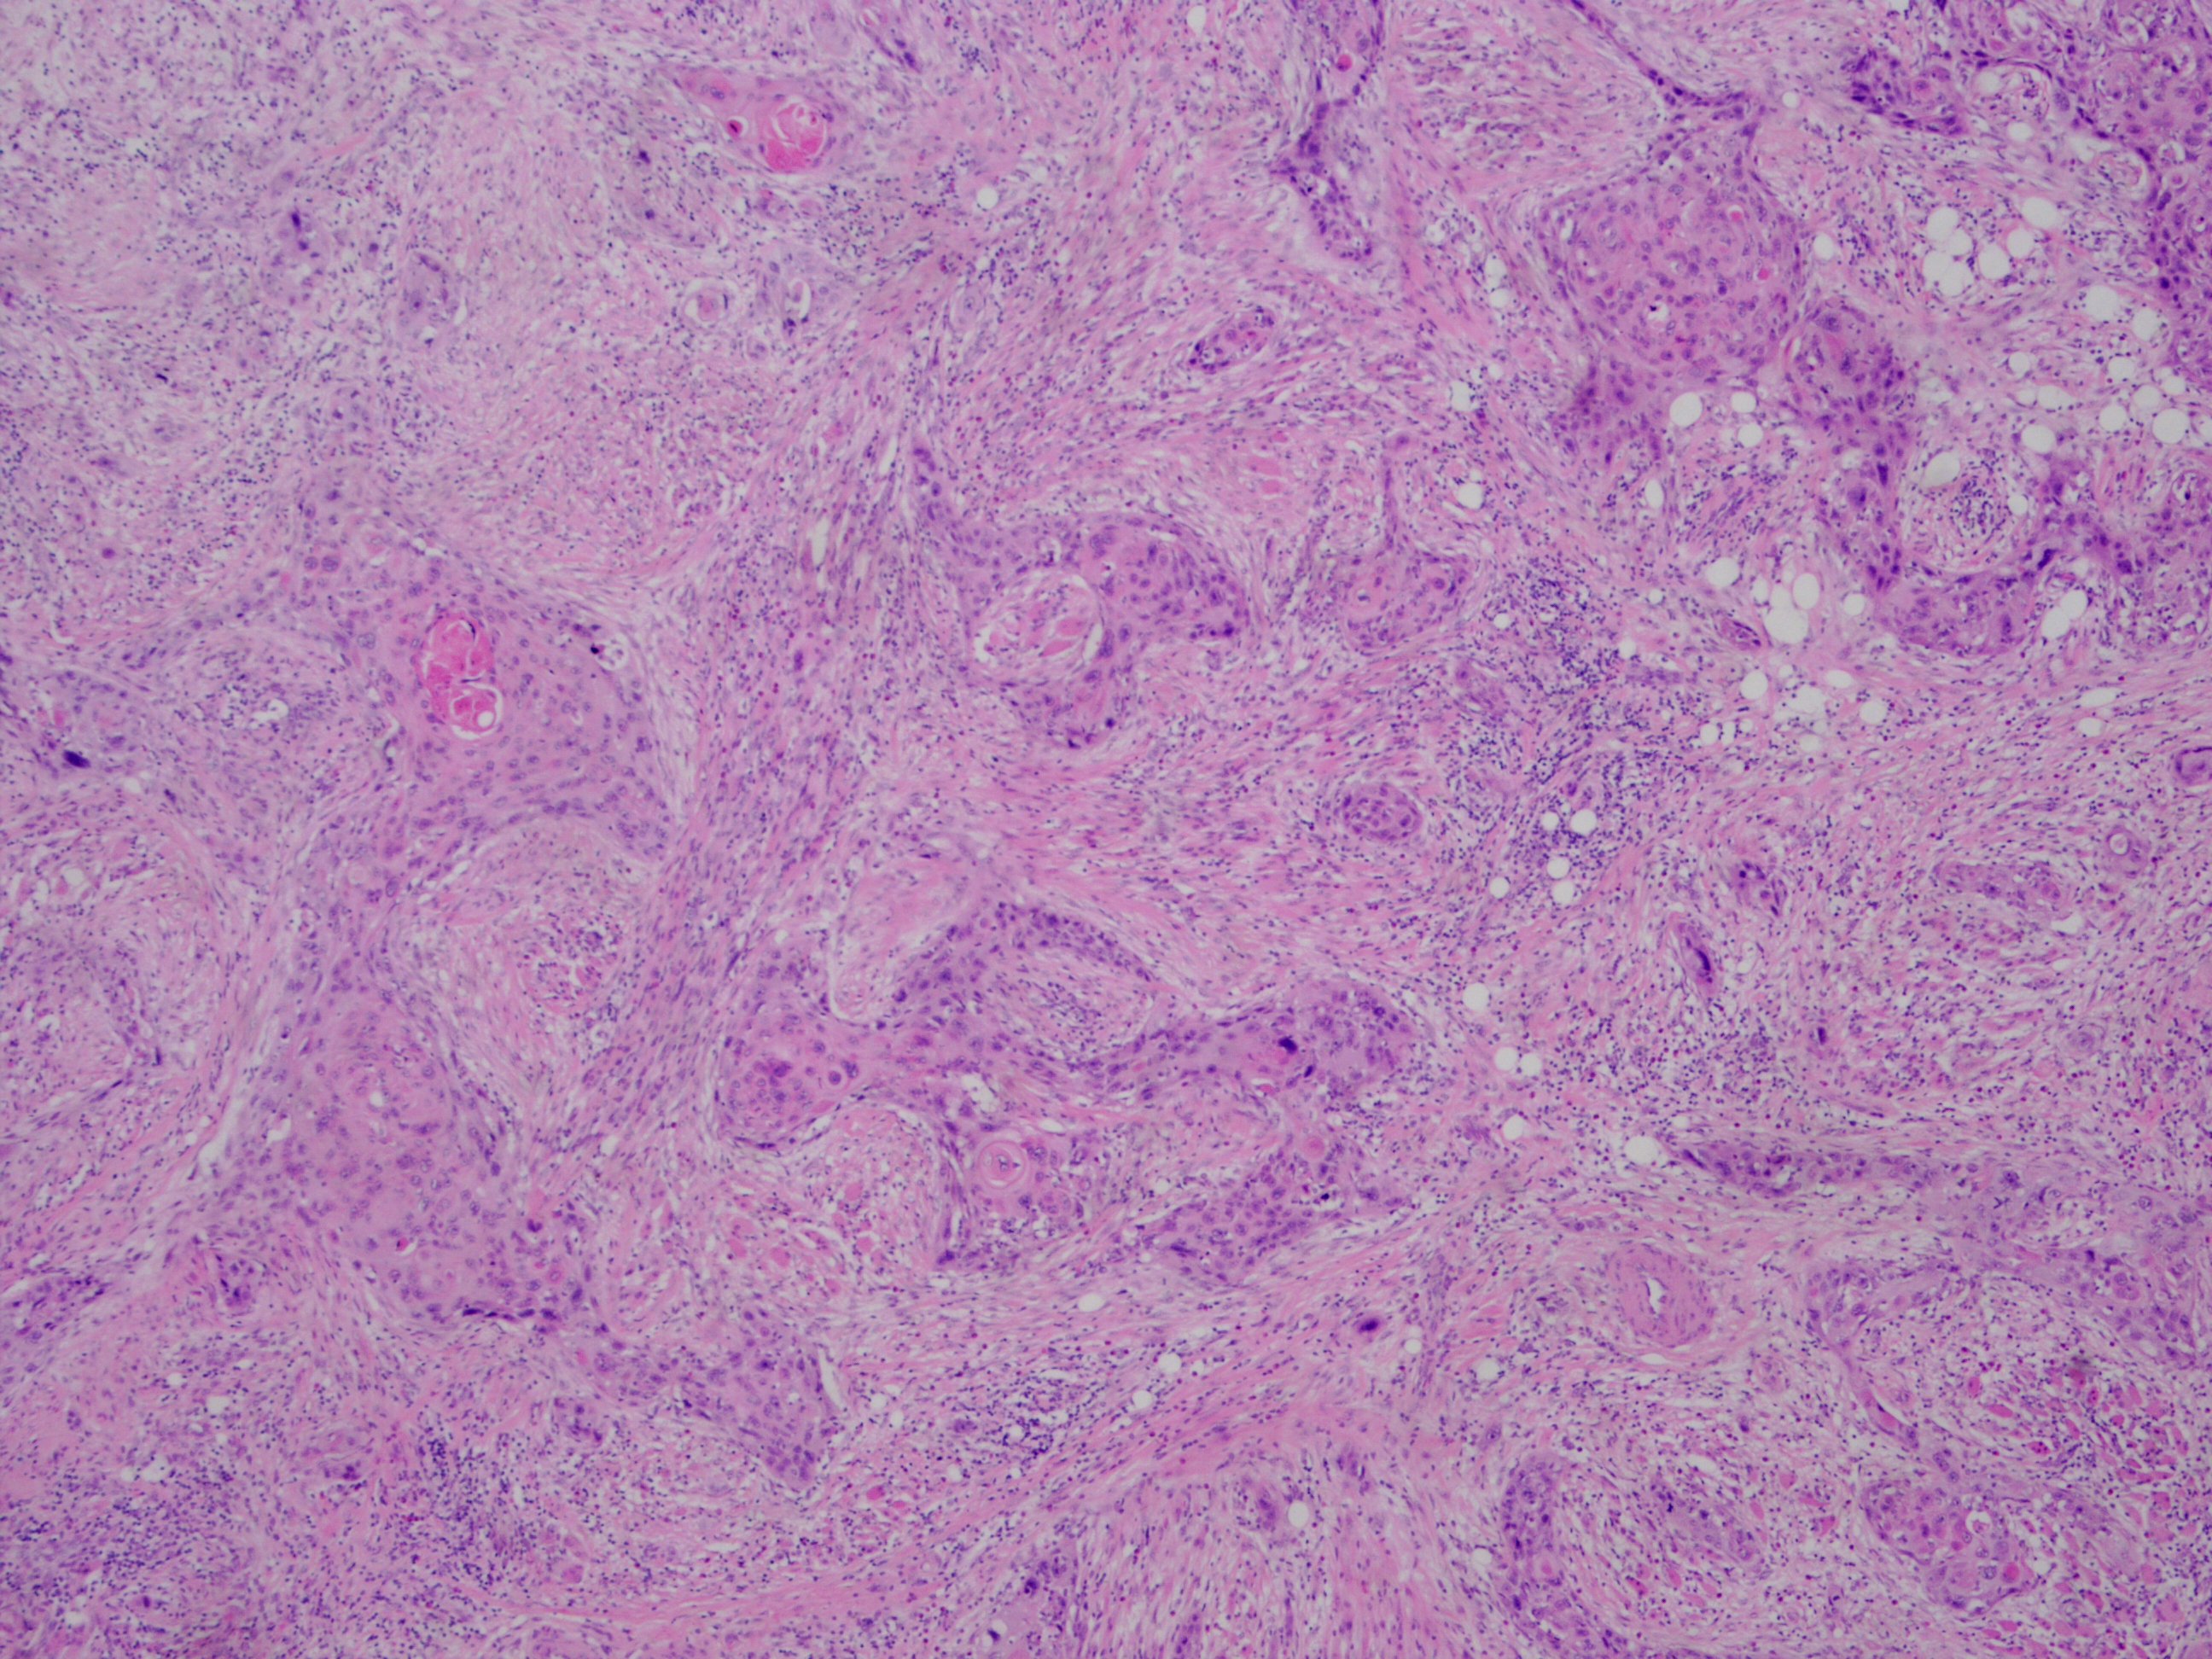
(H&E, 4× objective)
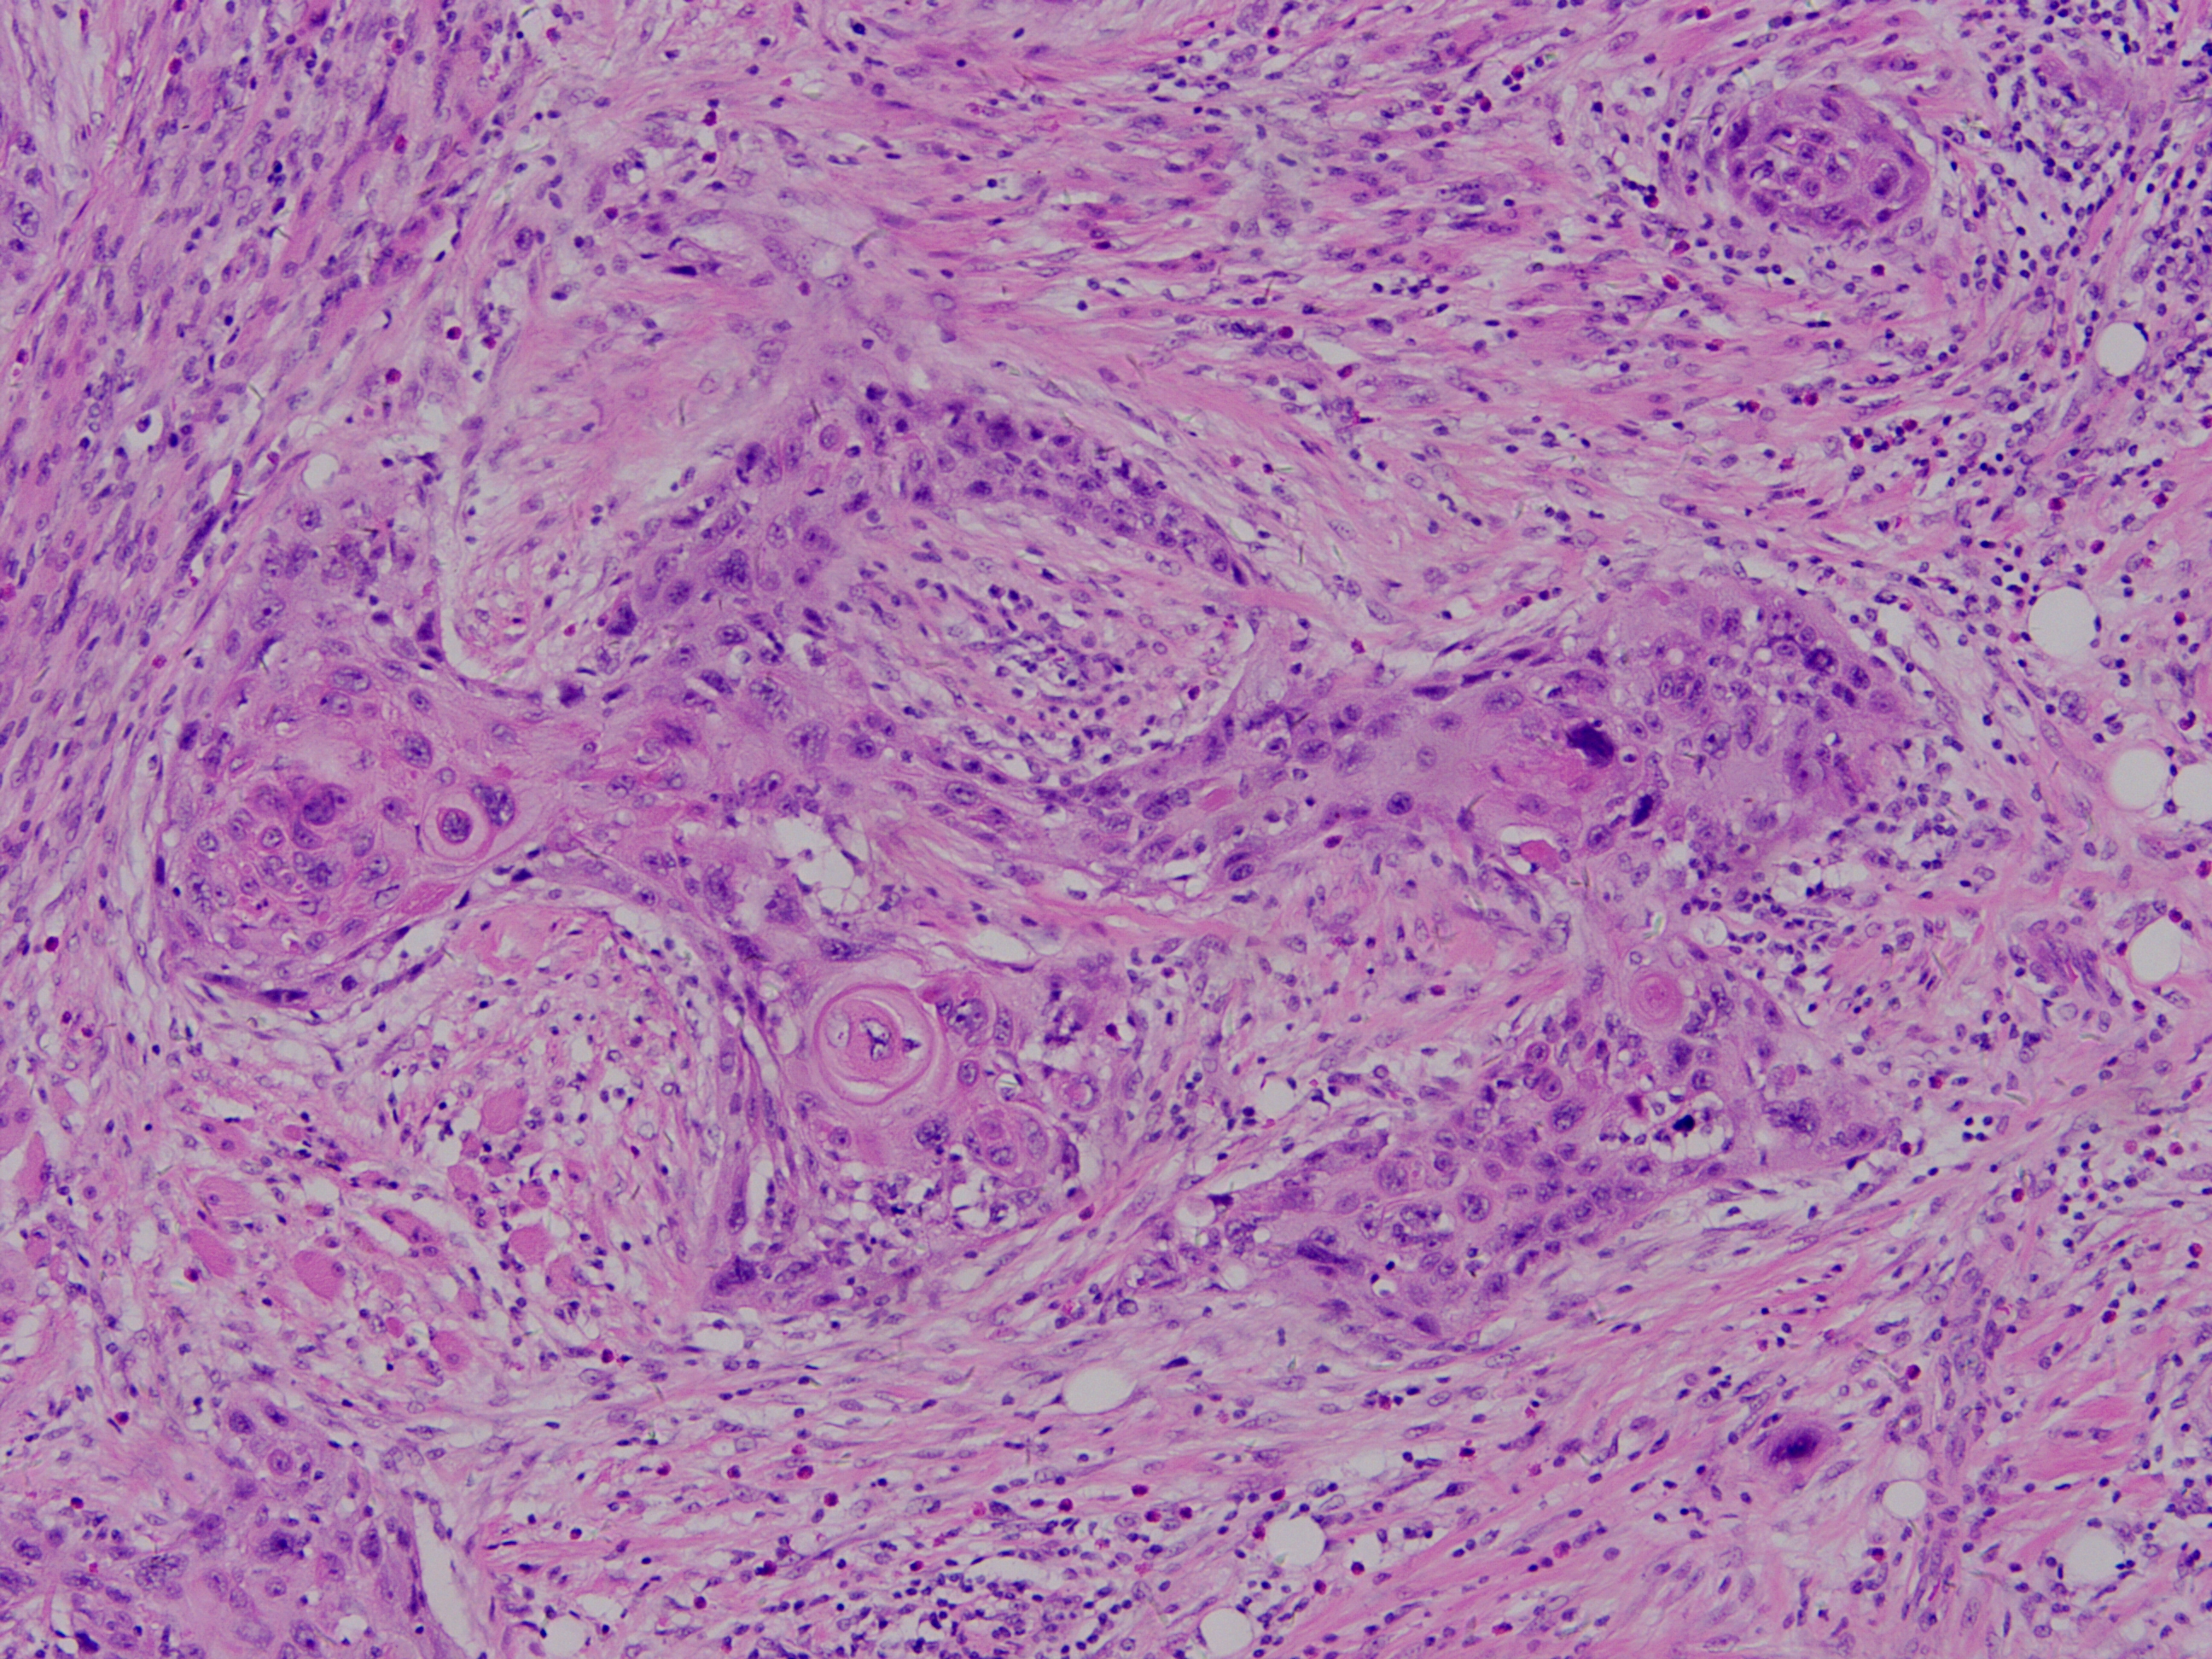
(H&E, 10× objective)
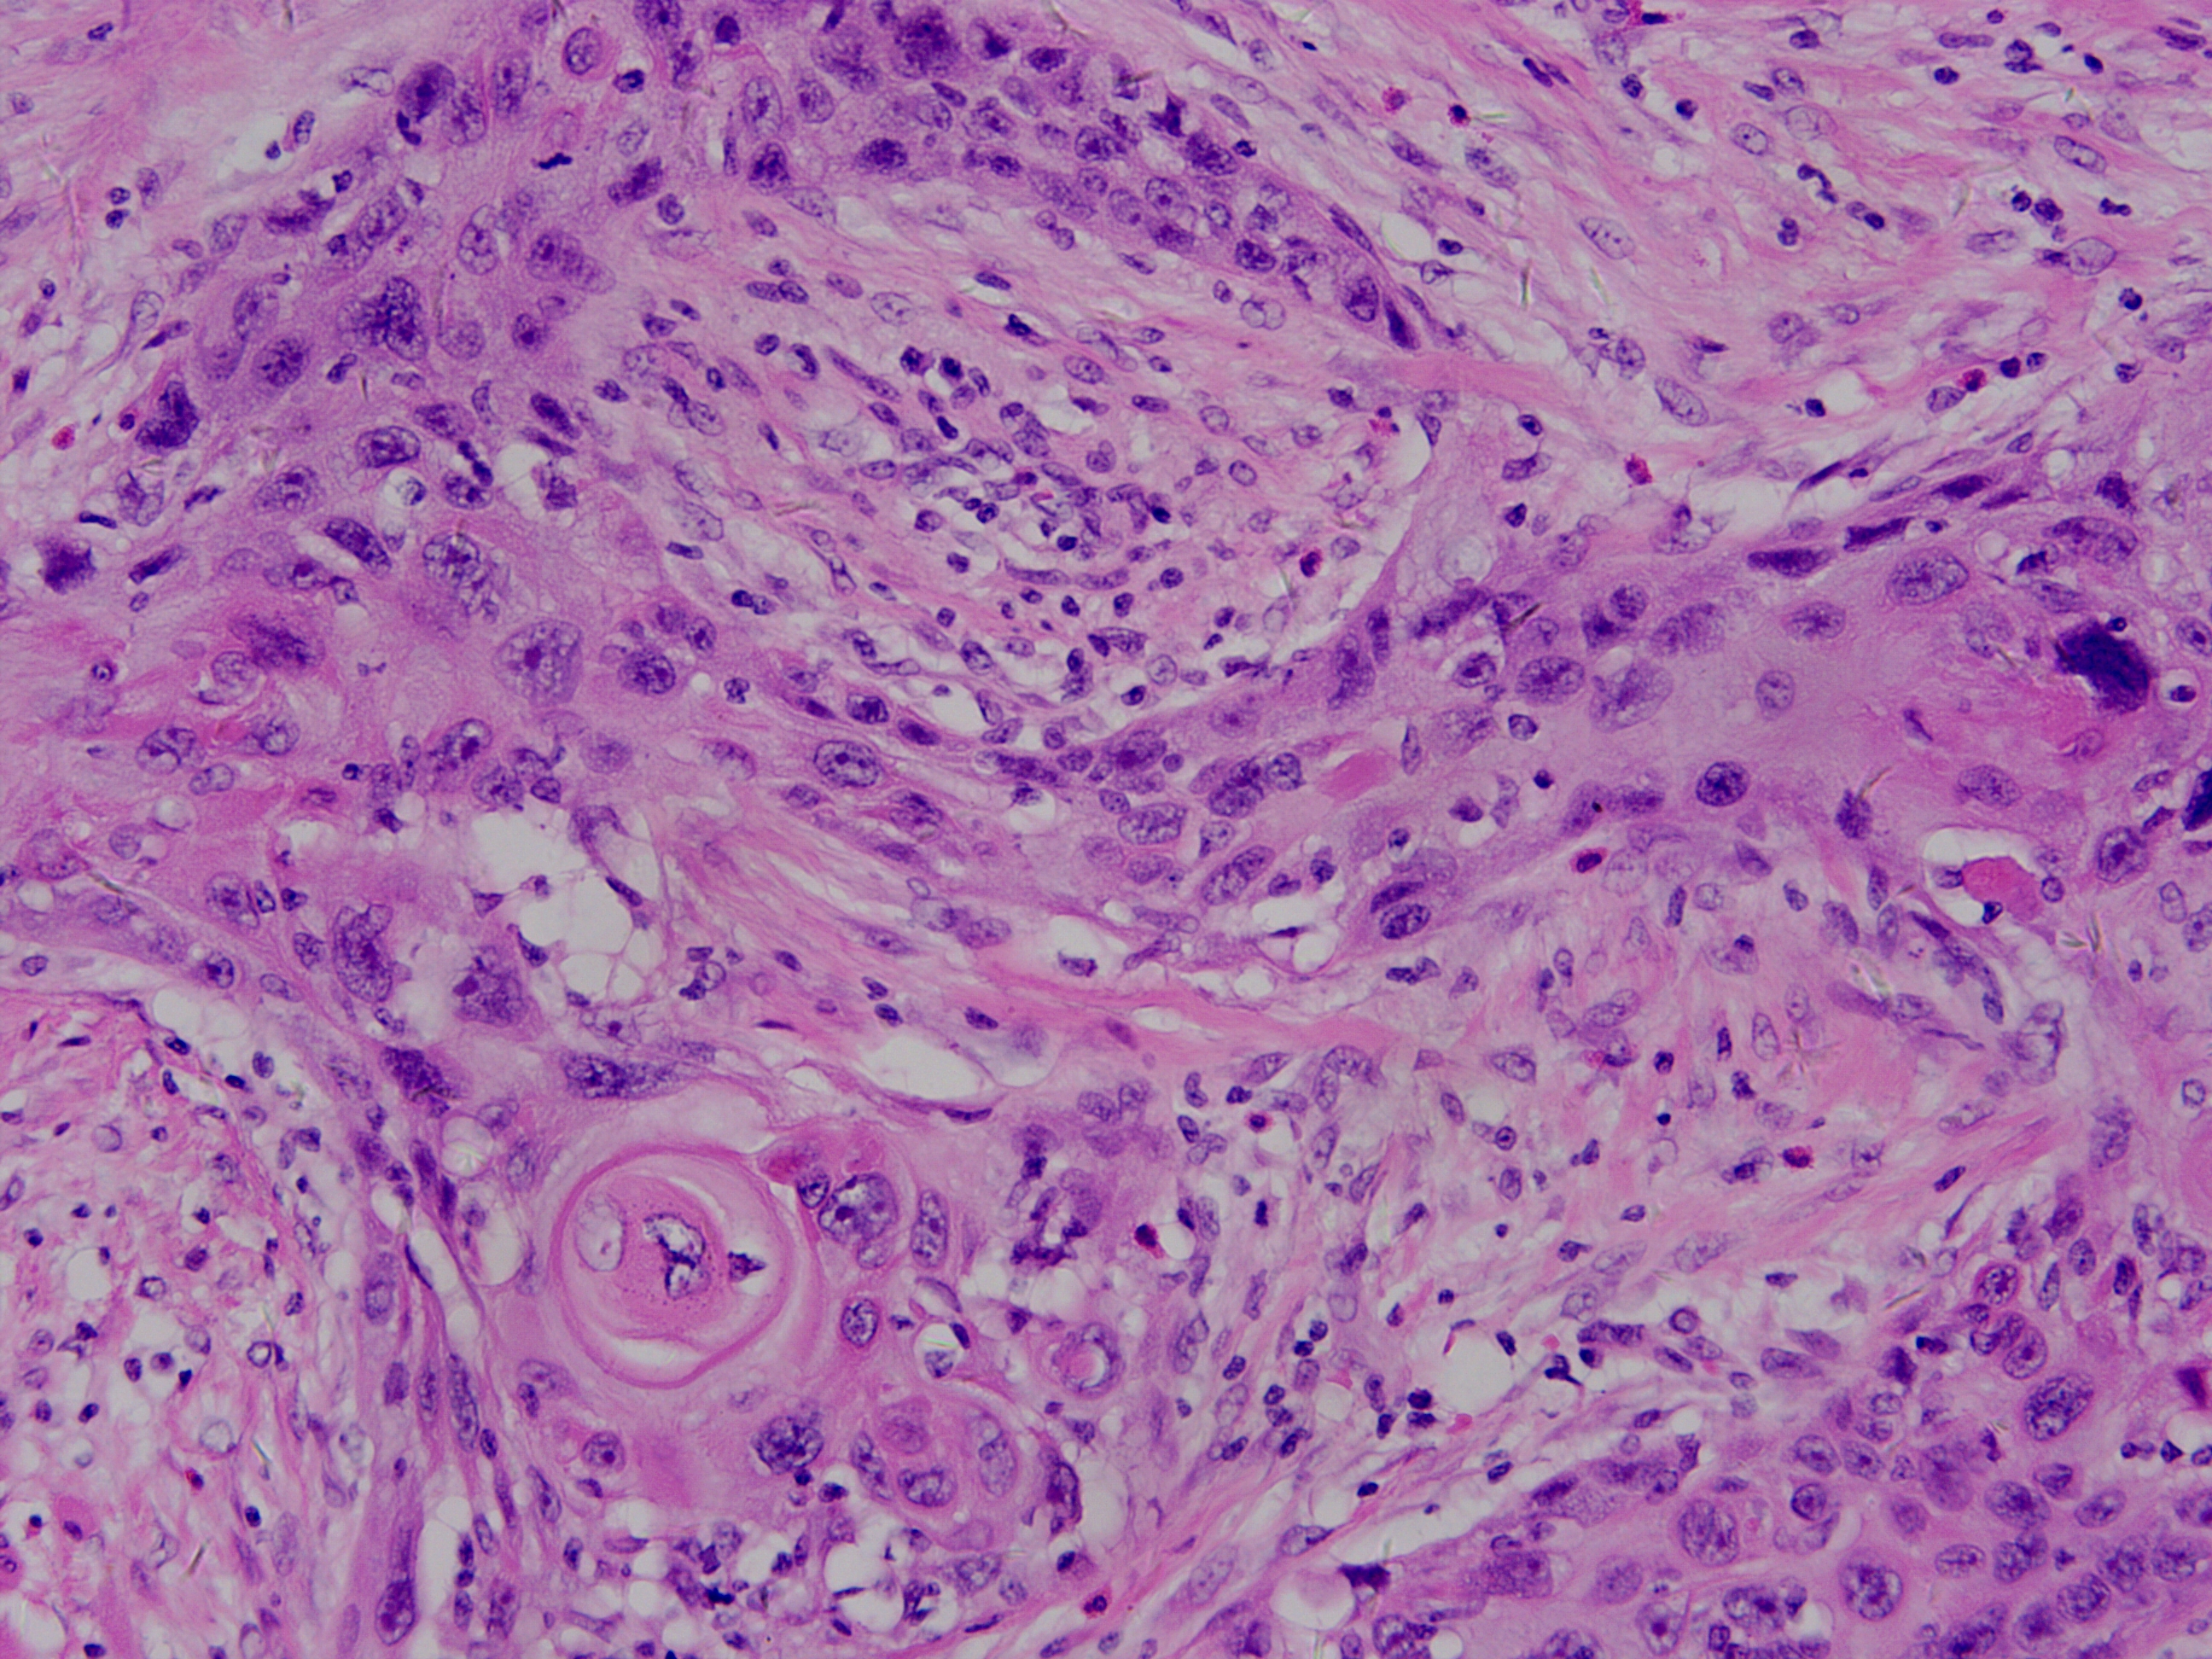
(H&E, 20× objective)
Three microscope photos: a lesion removed from the tongue, stained with H&E, showing the tumor core.
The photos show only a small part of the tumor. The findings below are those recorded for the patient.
Diagnosis: oral squamous cell carcinoma
Histologic grade: moderately differentiated
Vascular invasion: not recorded
Perineural invasion: not recorded
Regional lymph node metastasis: recorded
Surgical margin: negative